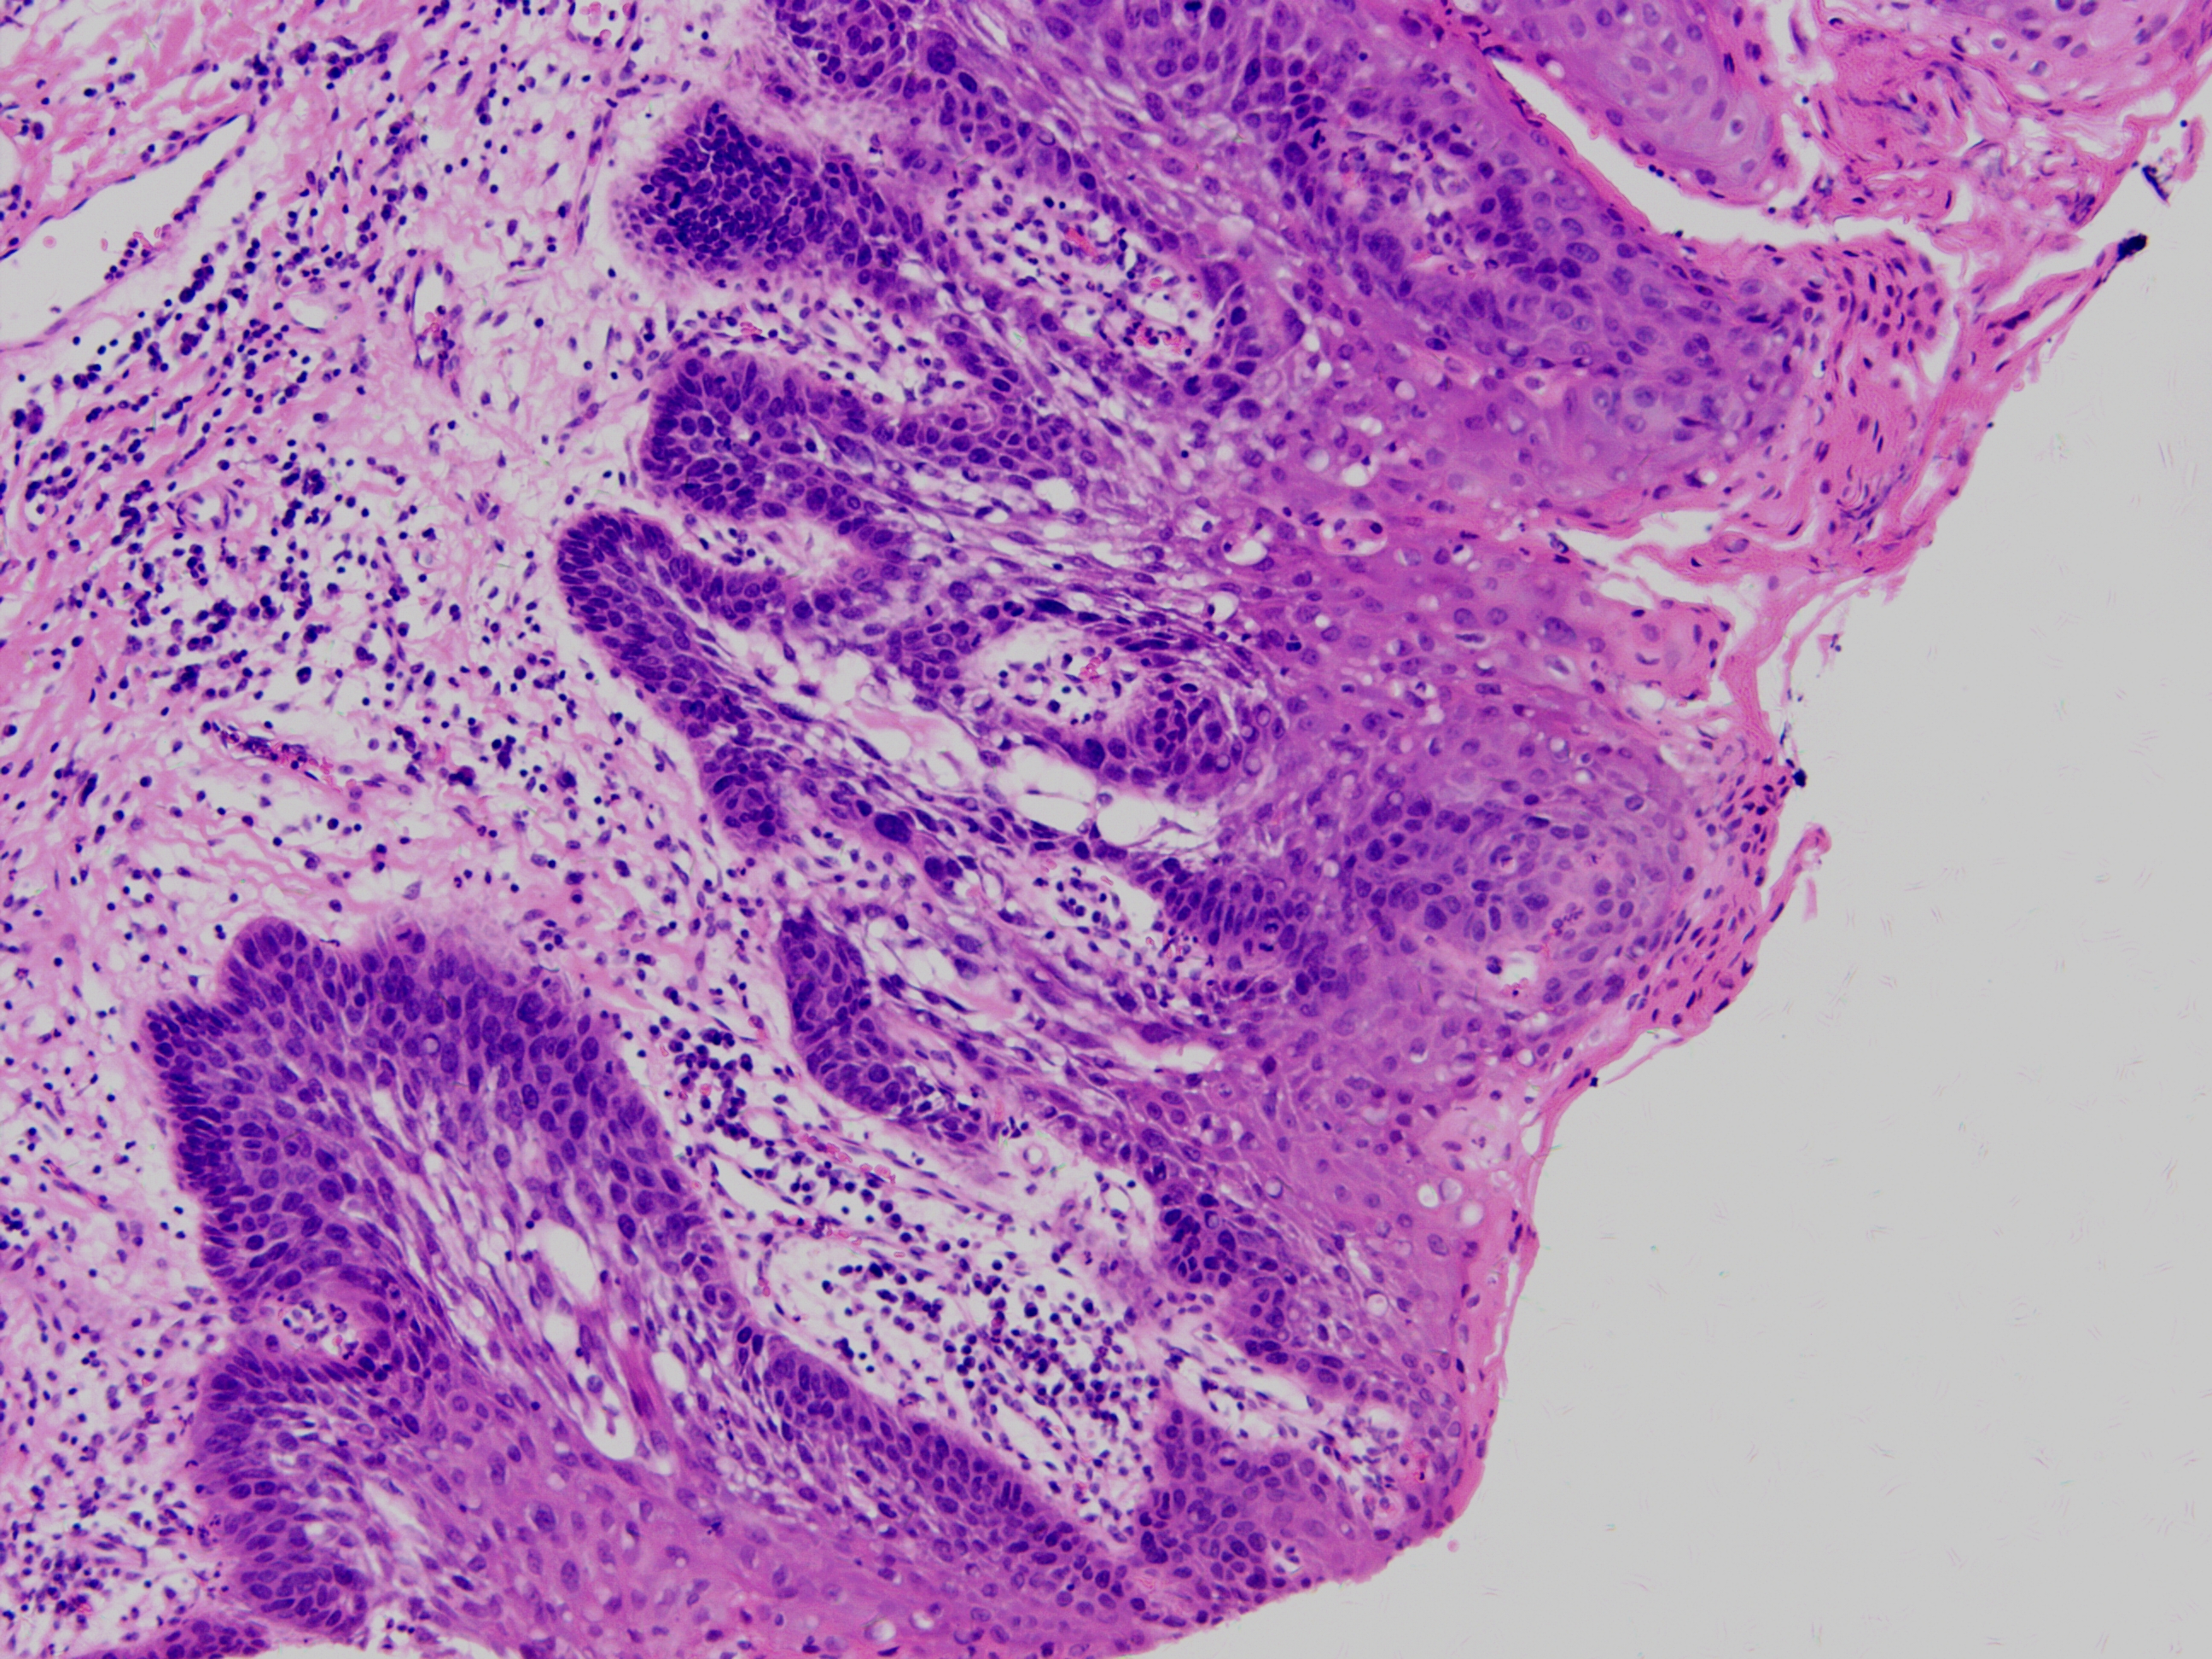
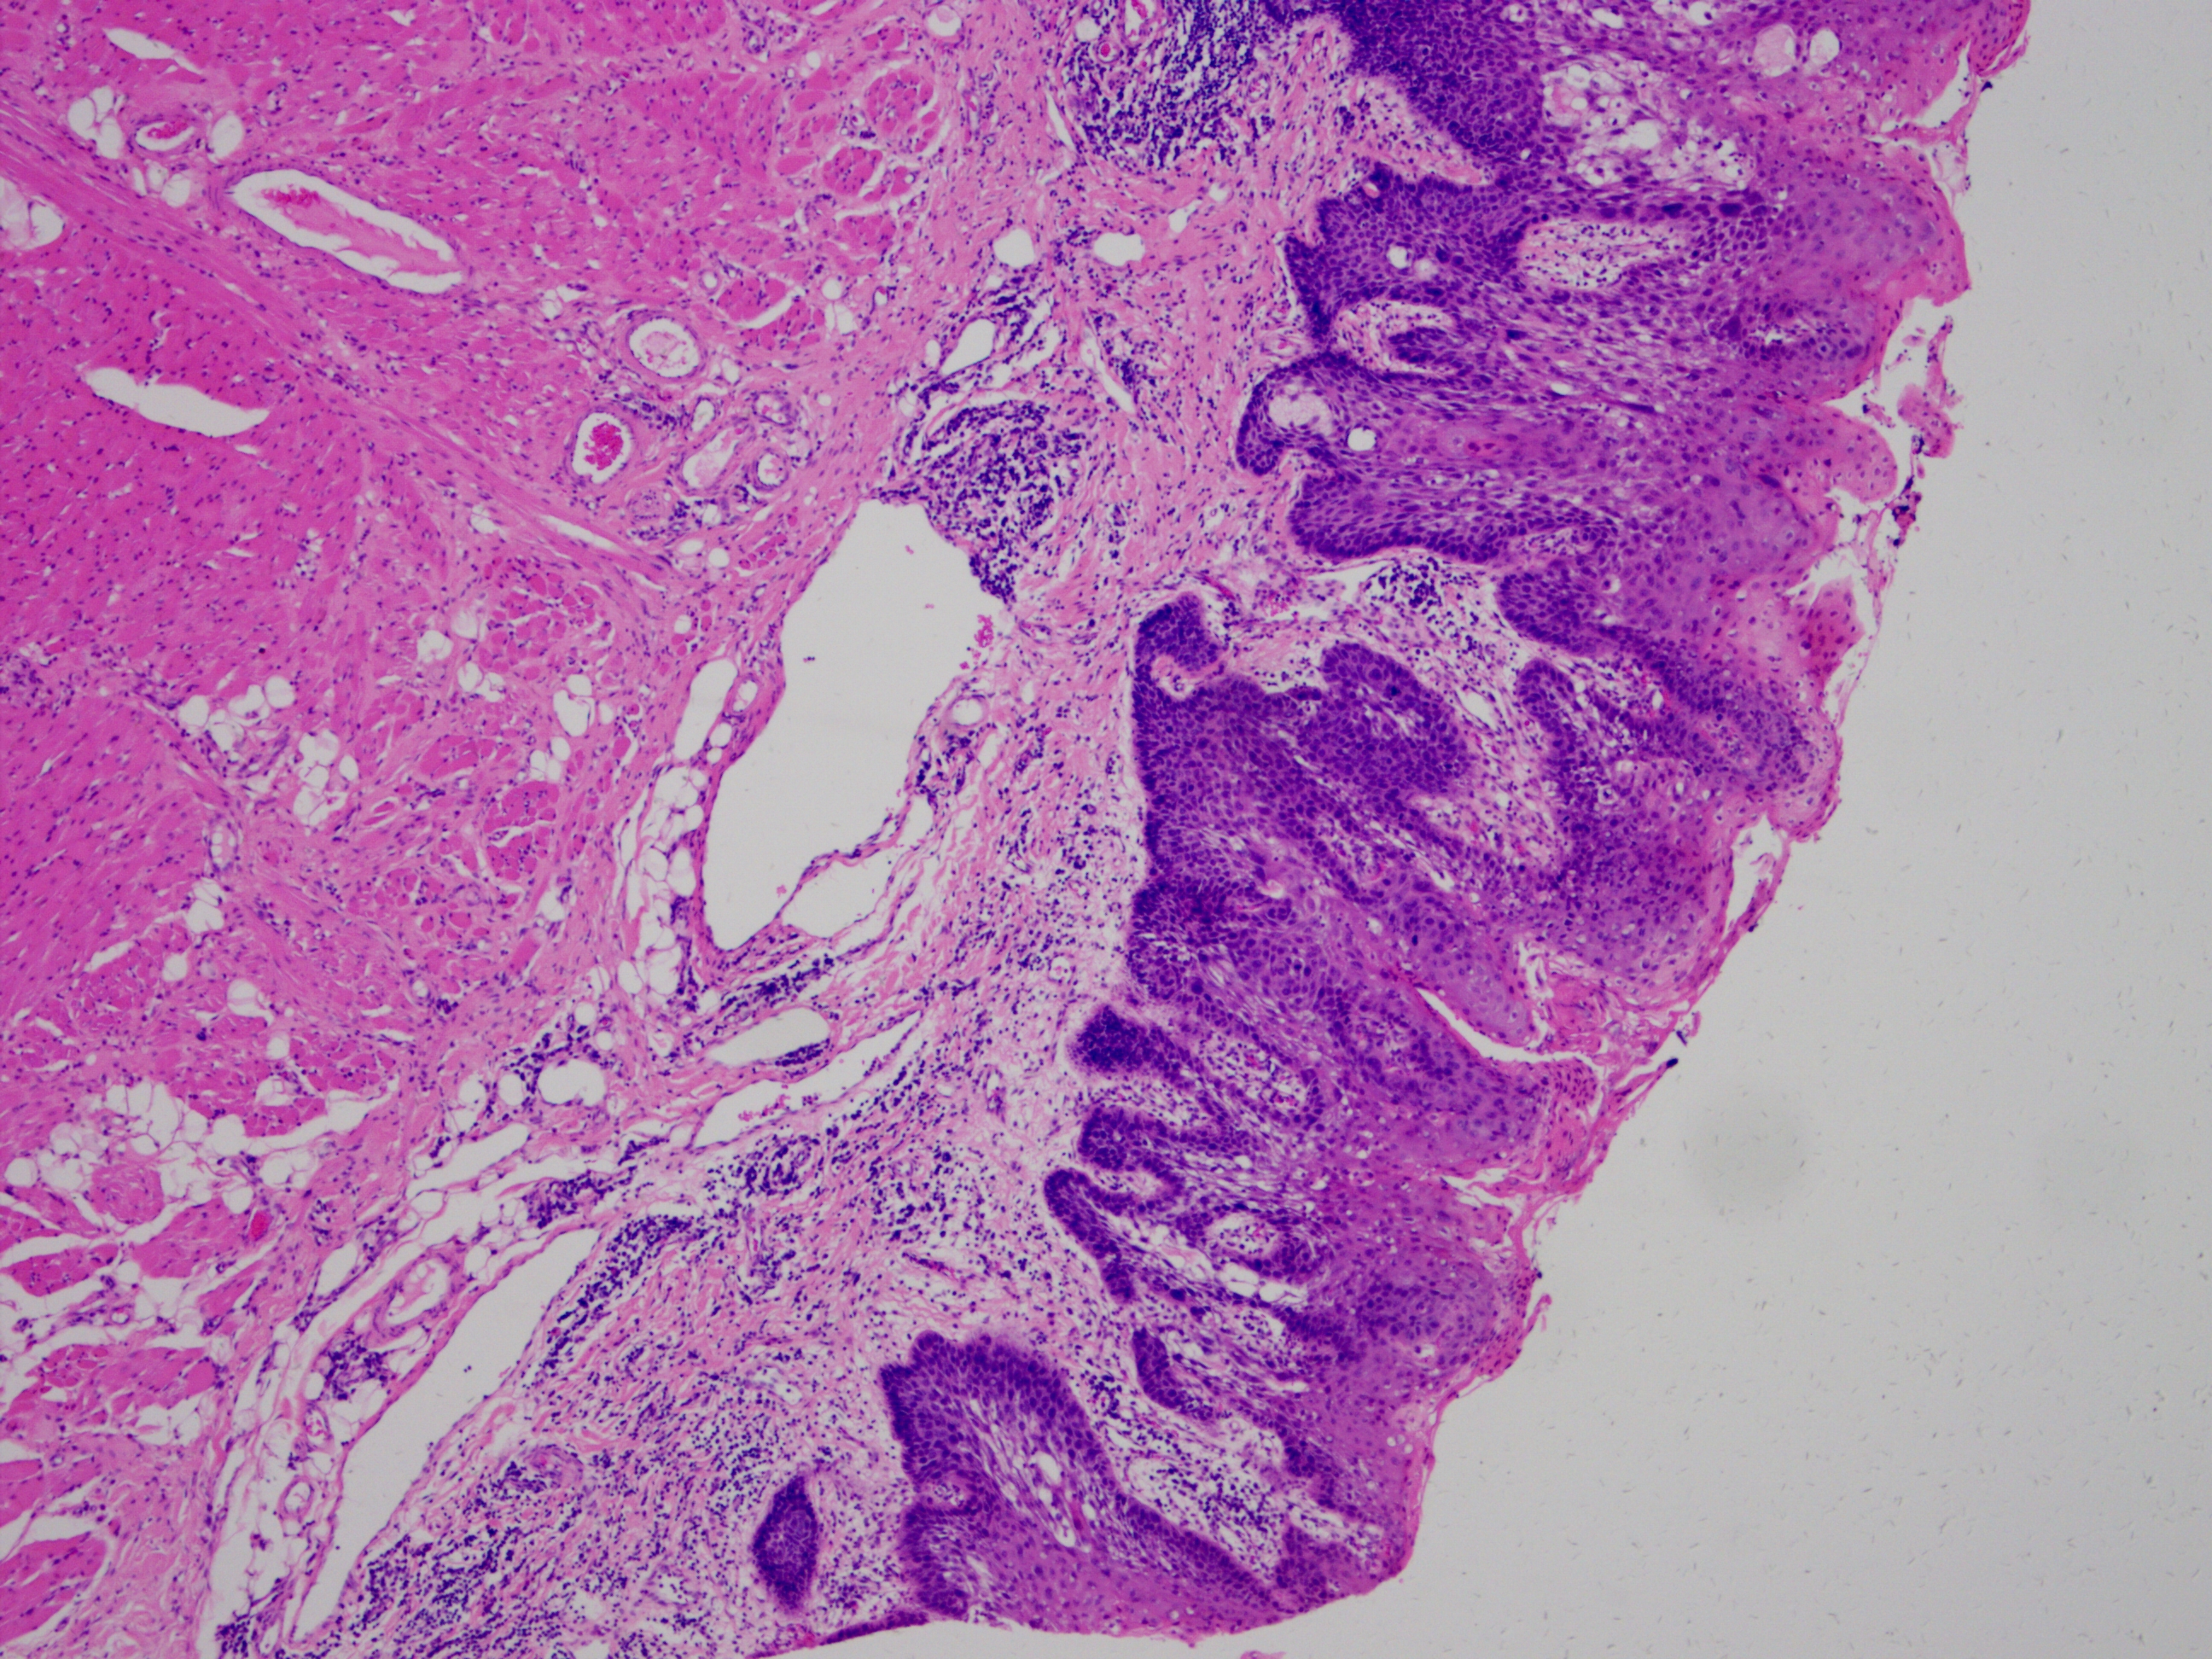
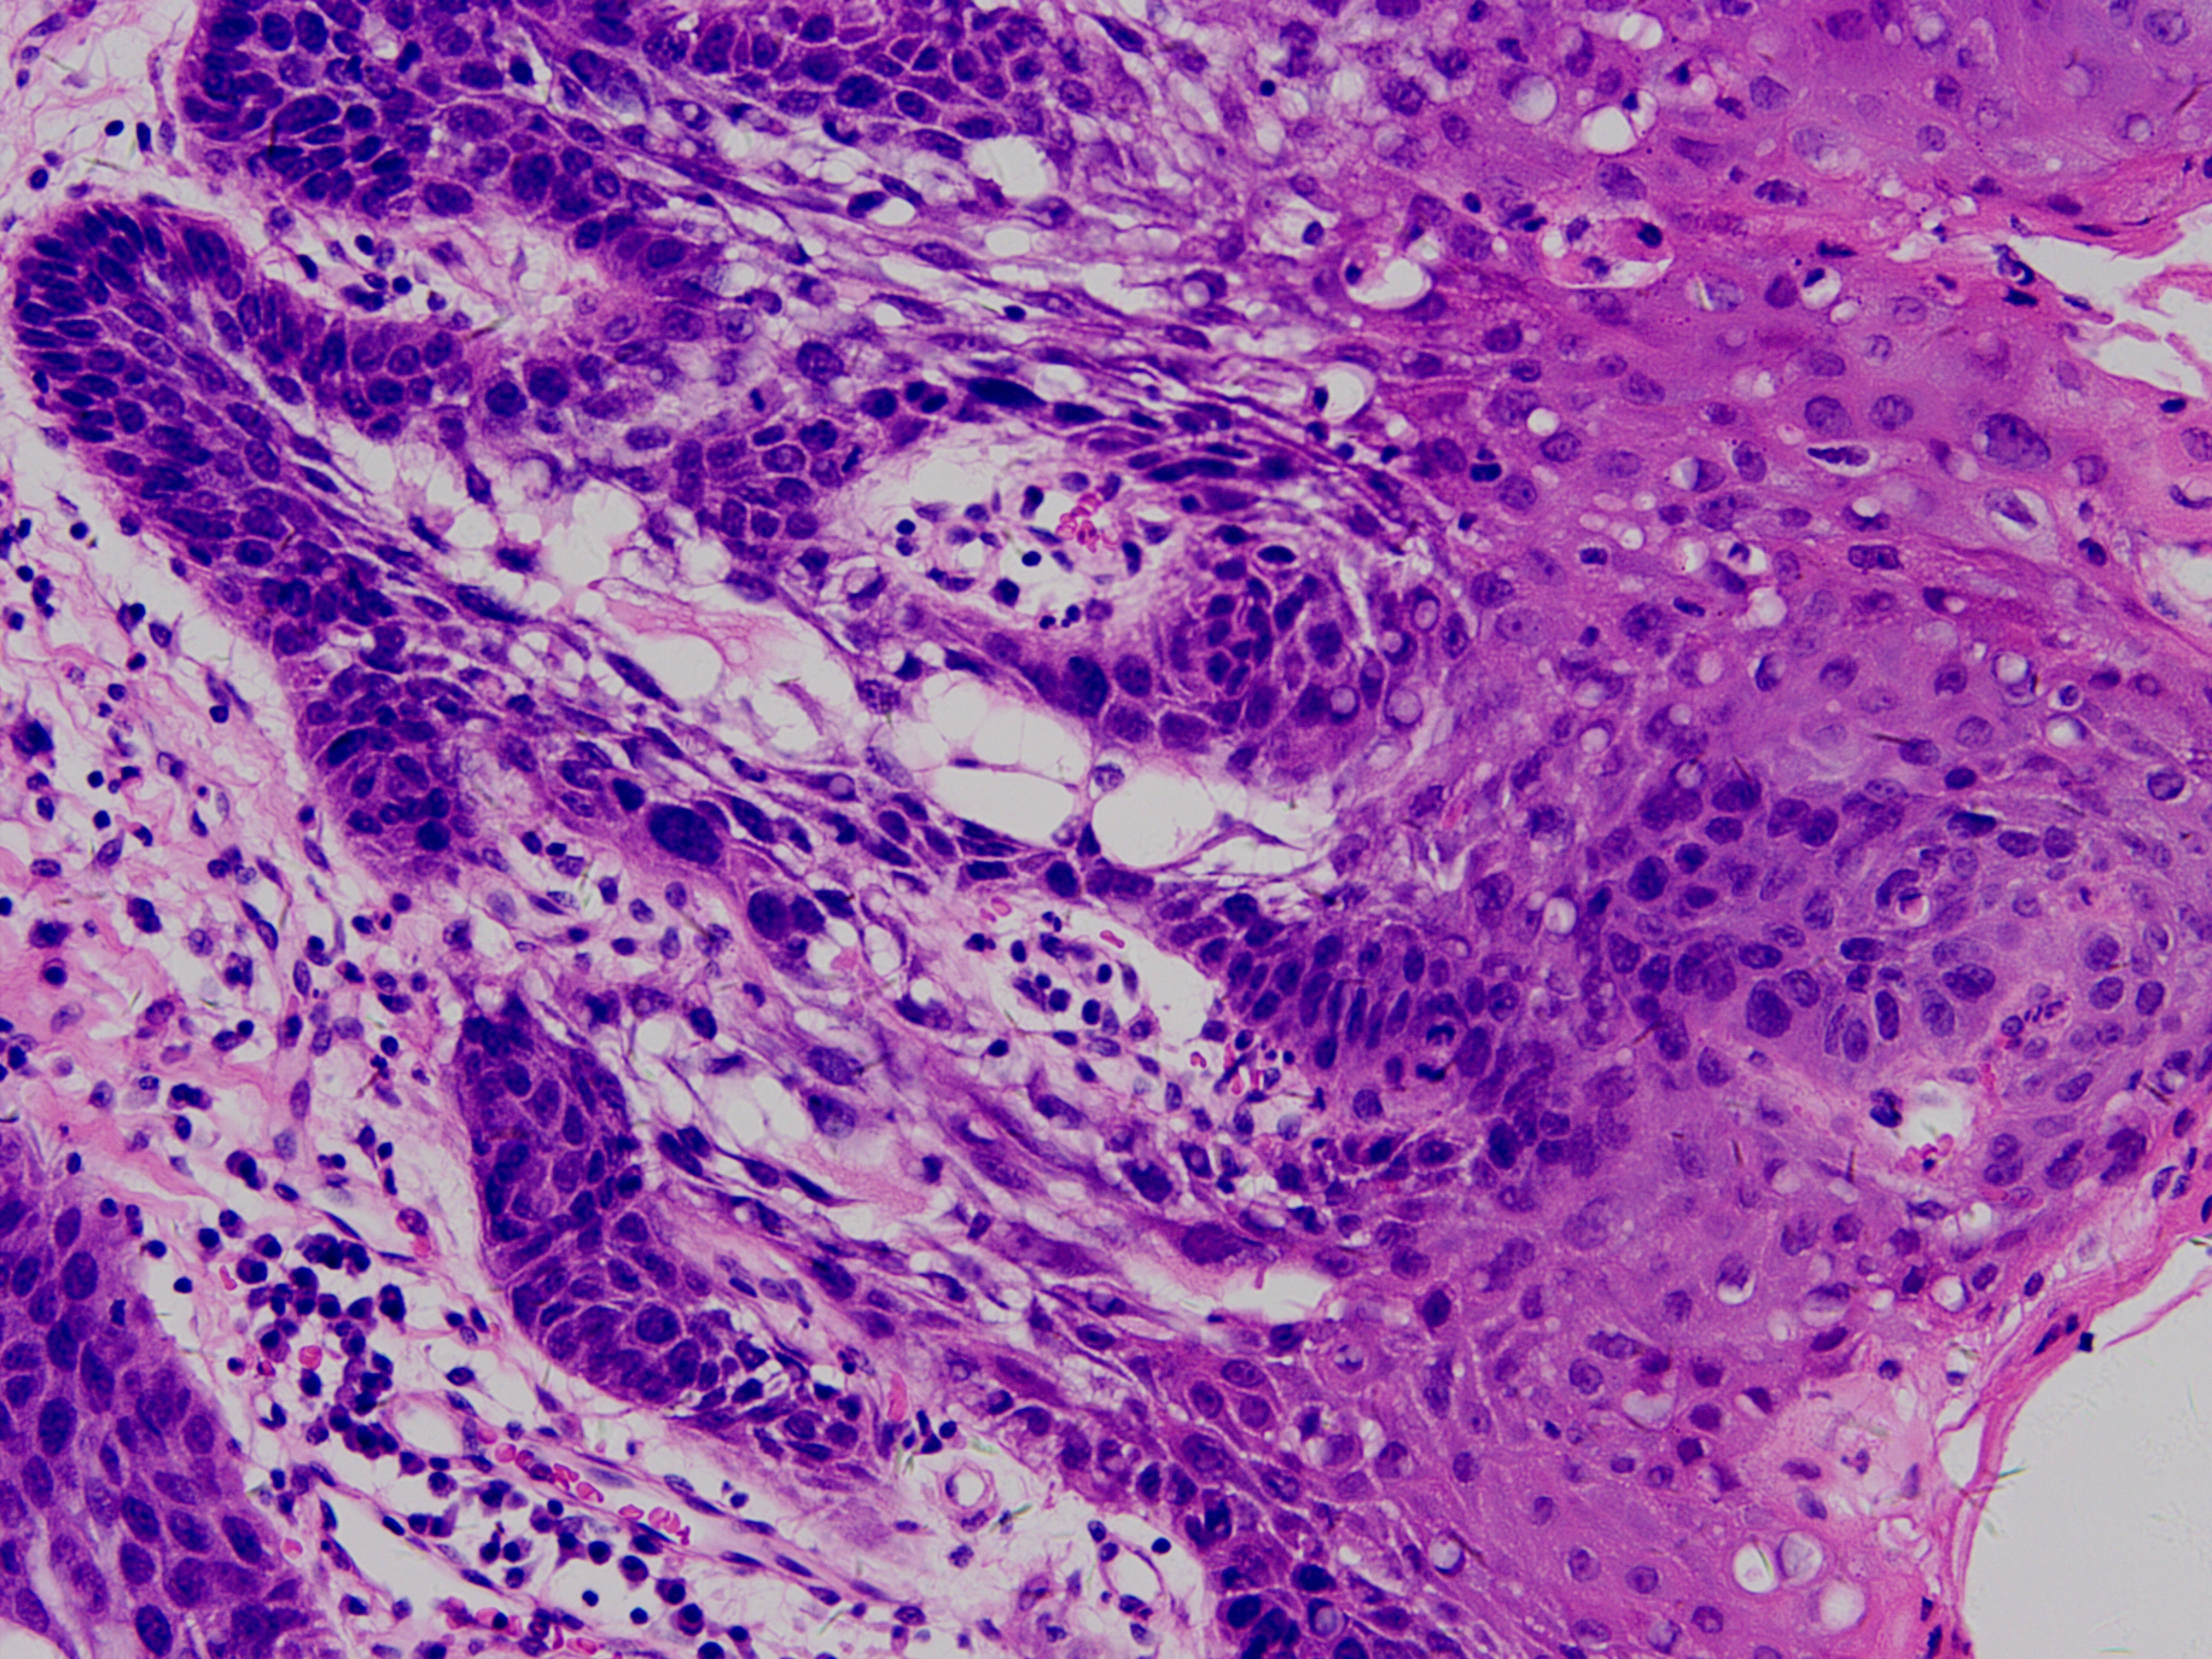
H&E-stained tissue from a patient who had surgery for a lesion of the tongue. The photos show the tumor at original magnifications of x100, x40 and x200, in that order.
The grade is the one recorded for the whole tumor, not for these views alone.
The recorded diagnosis is well differentiated squamous cell carcinoma (G1).